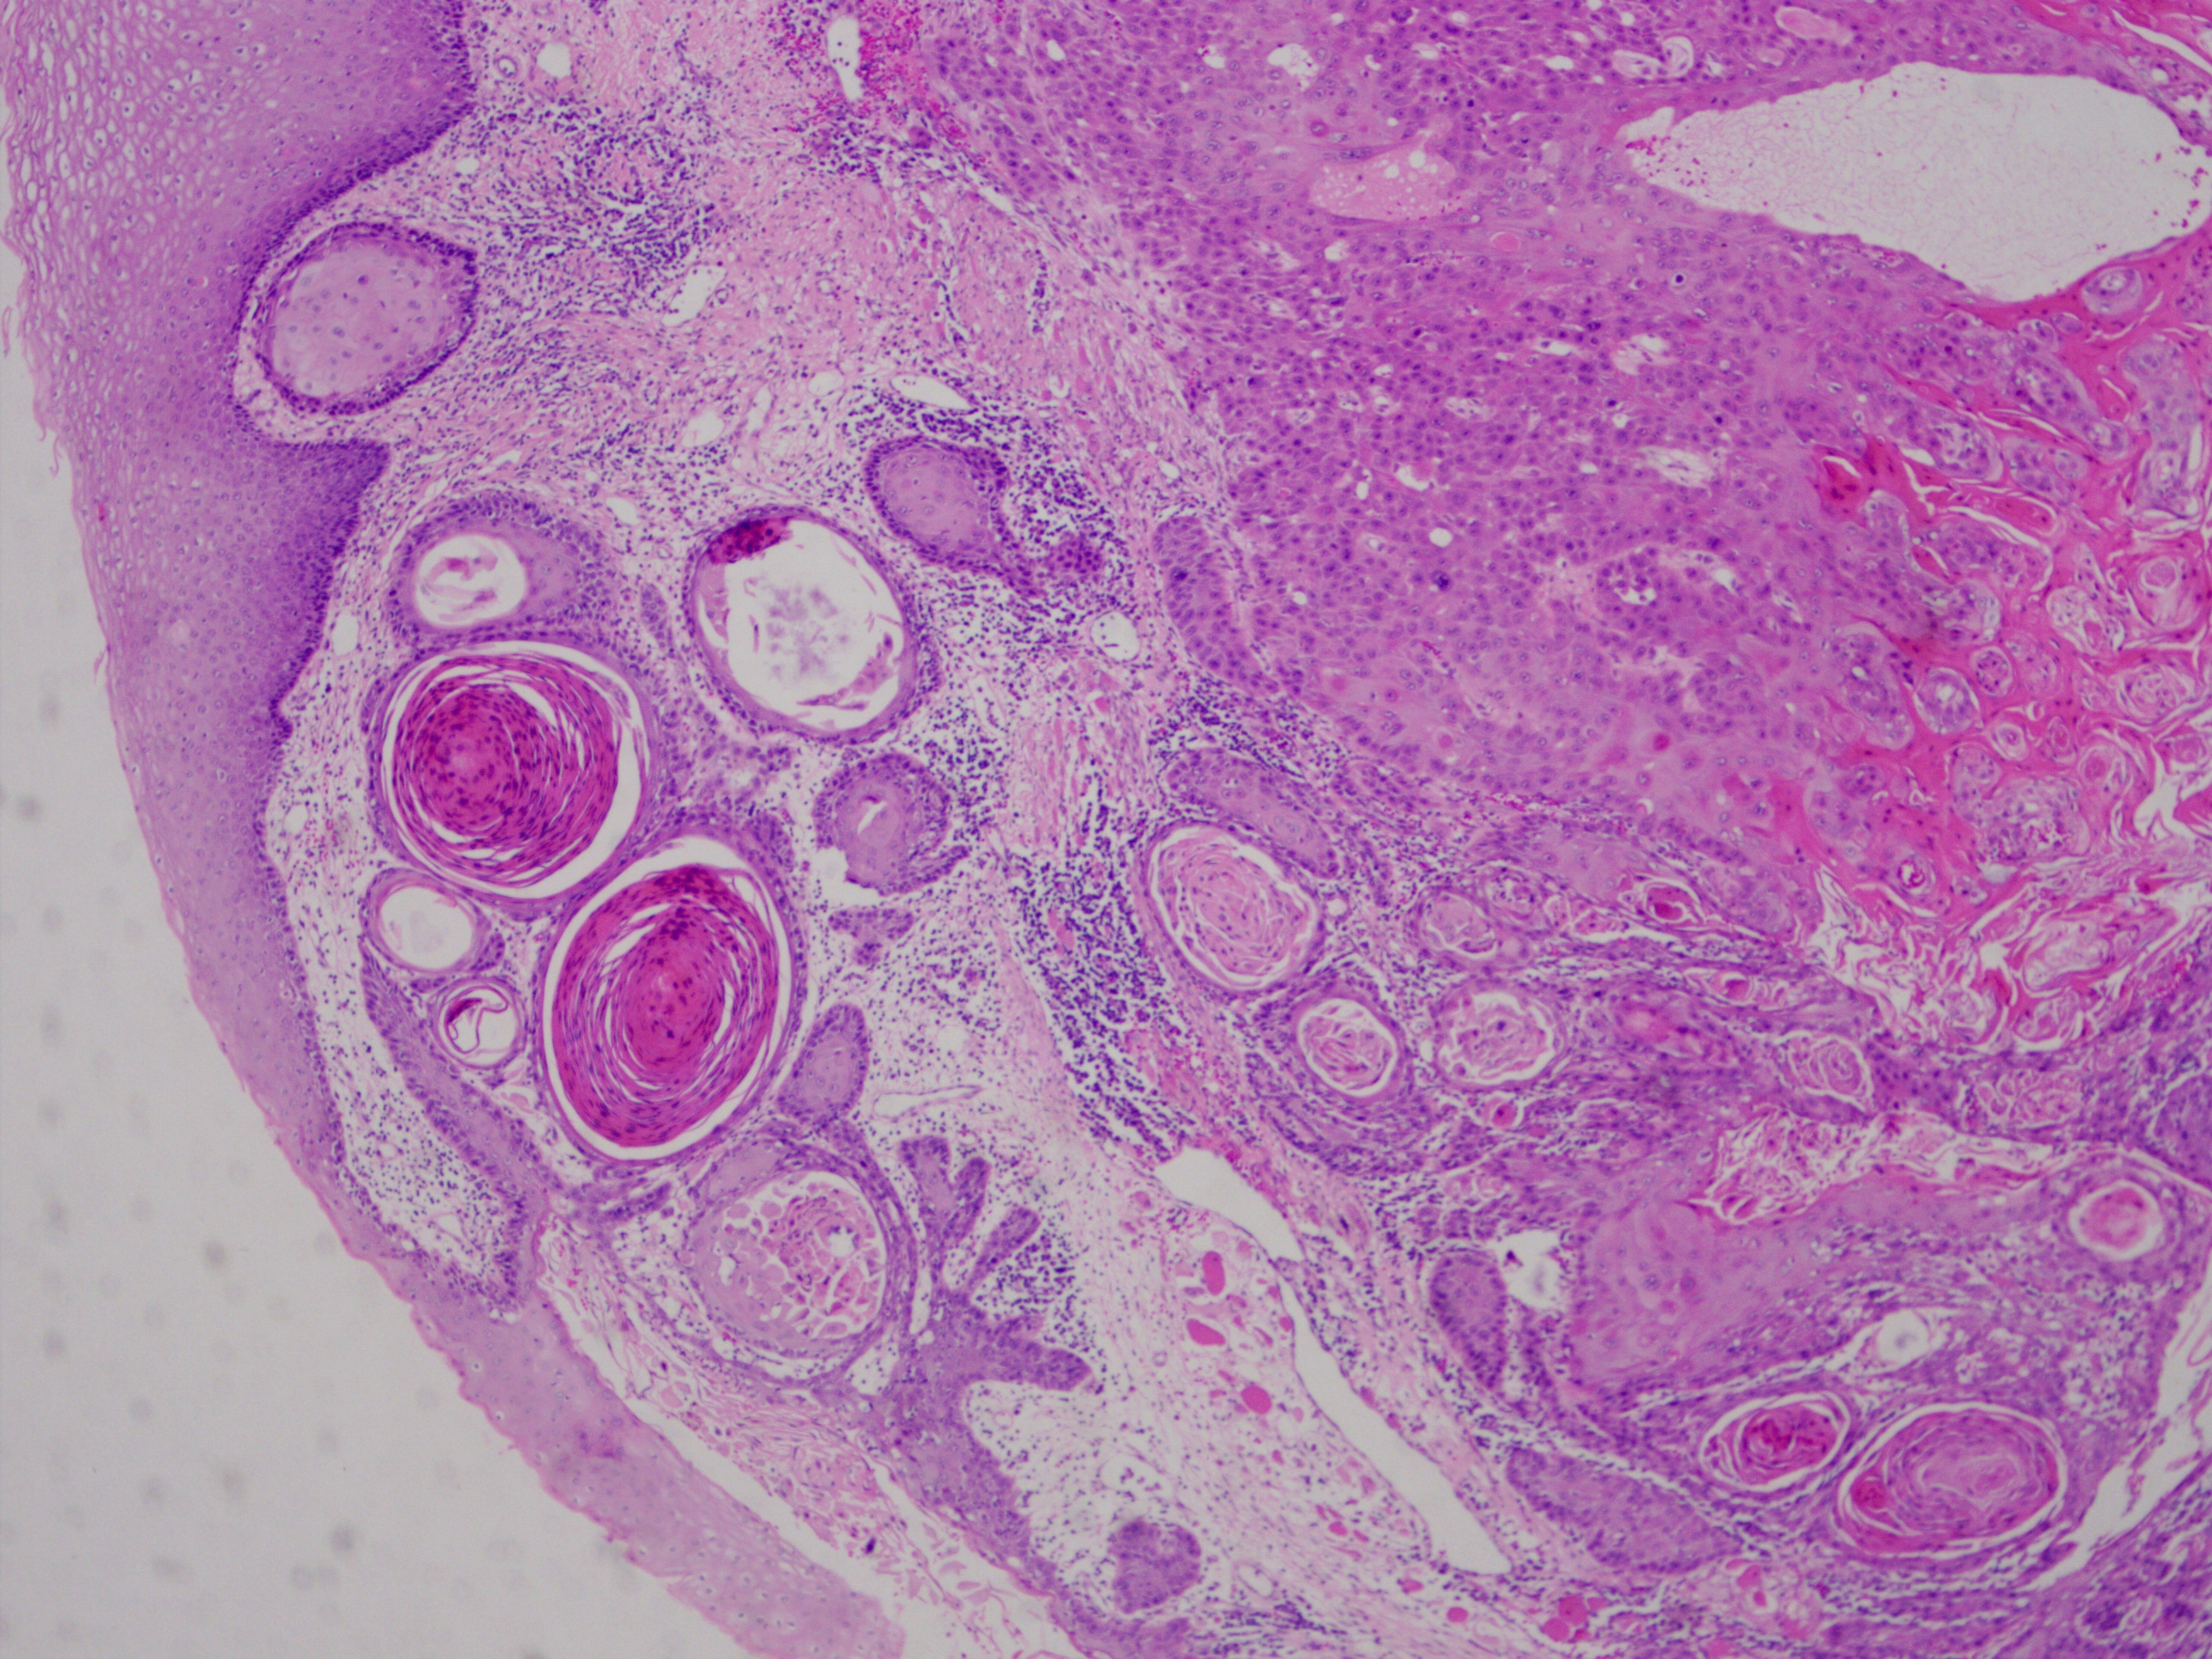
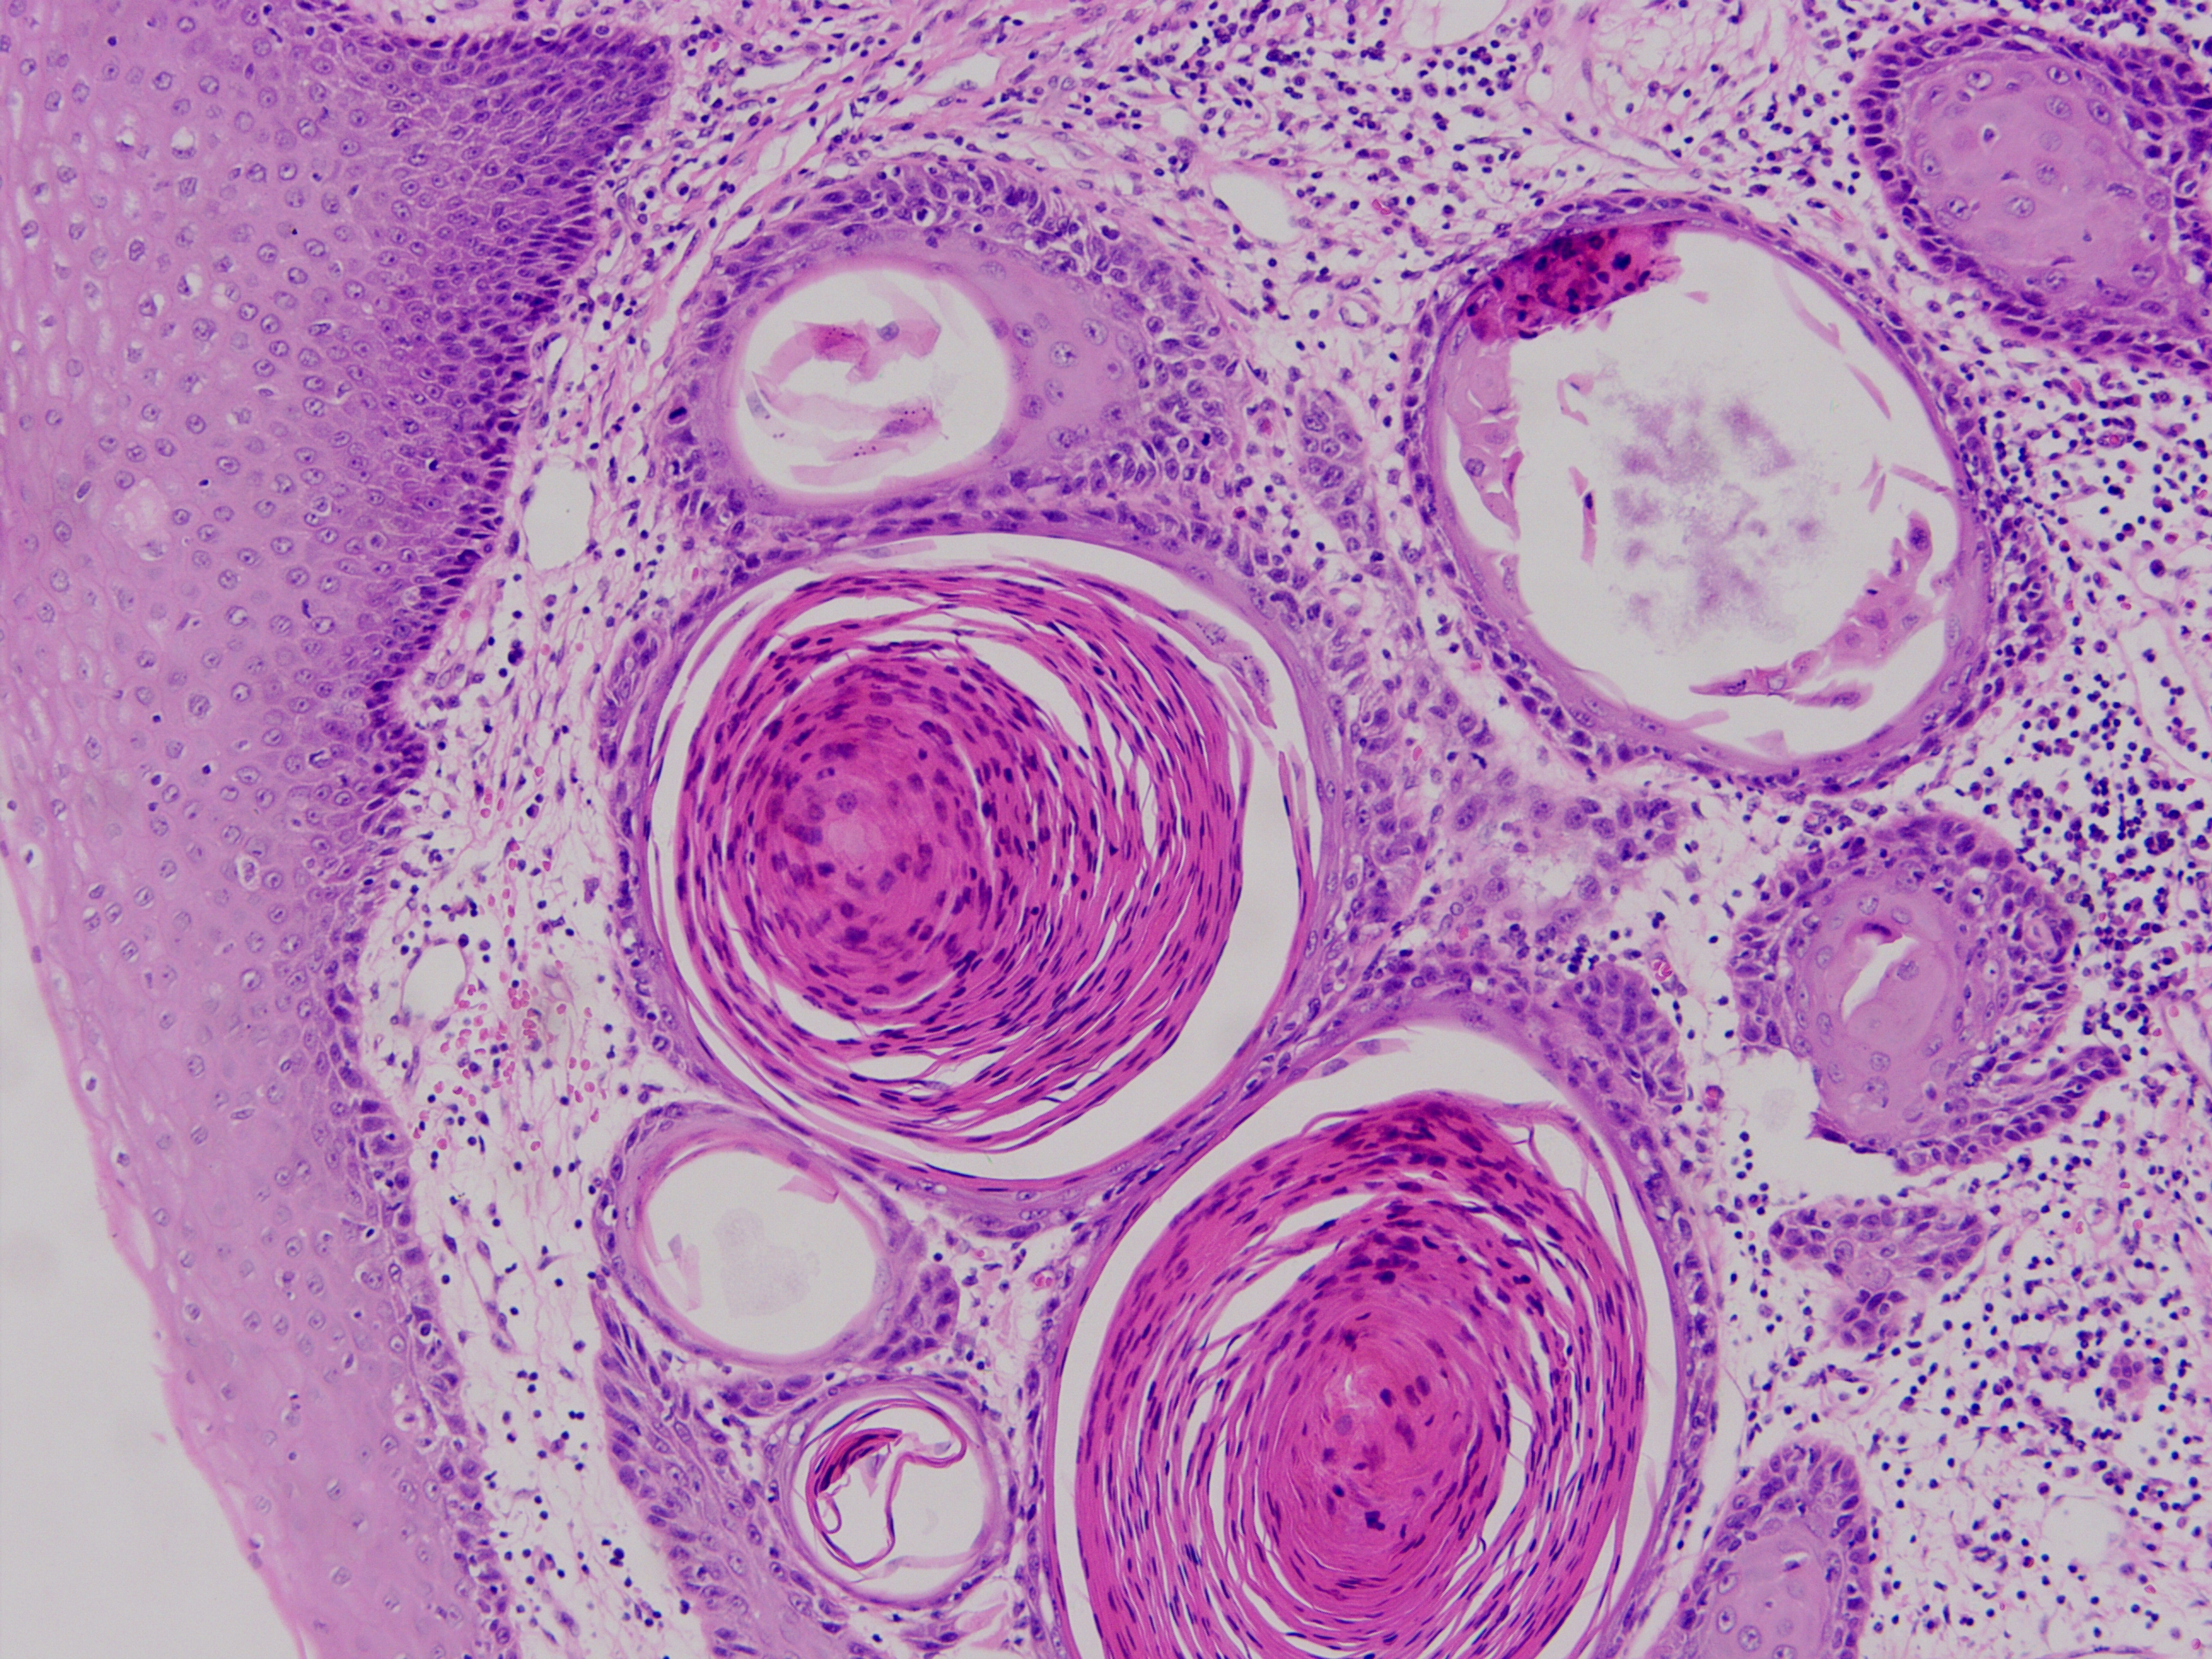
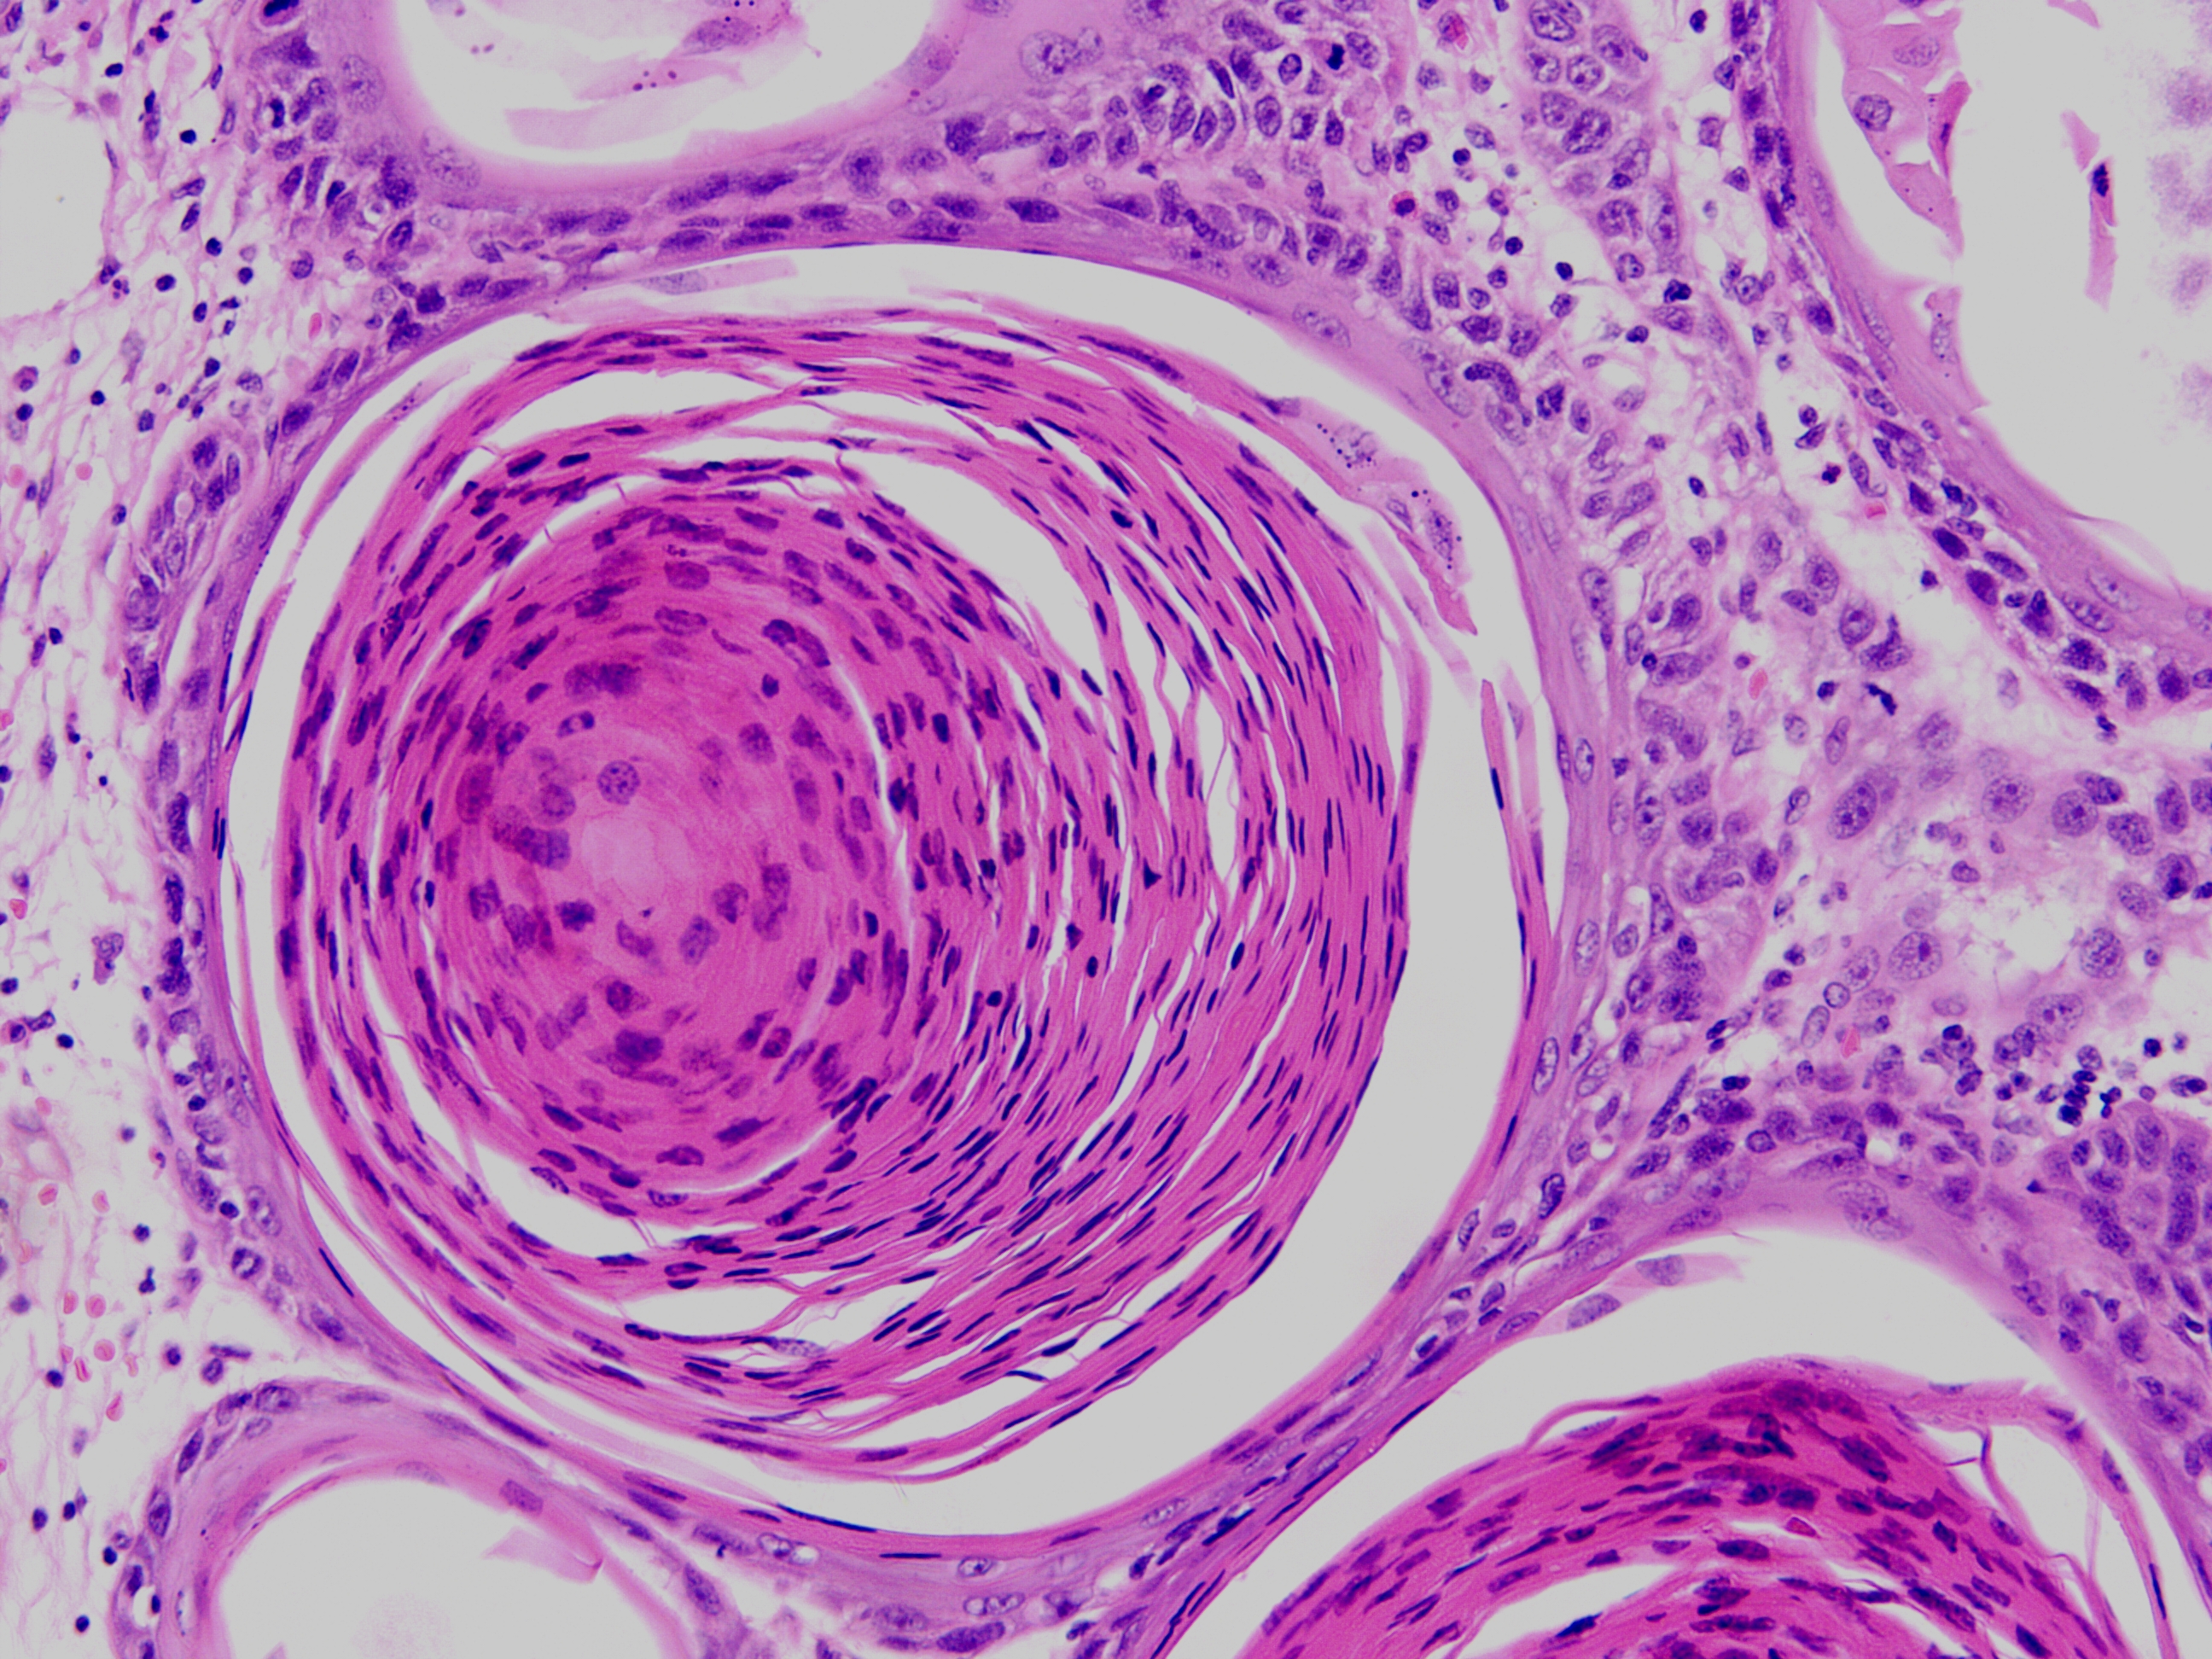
Light microscopy, hematoxylin and eosin stain, tissue from the tongue. In view is the tumor at ×40, ×100 and ×200, in that order.
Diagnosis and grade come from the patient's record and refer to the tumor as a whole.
The tumor was diagnosed as squamous cell carcinoma, moderately differentiated.